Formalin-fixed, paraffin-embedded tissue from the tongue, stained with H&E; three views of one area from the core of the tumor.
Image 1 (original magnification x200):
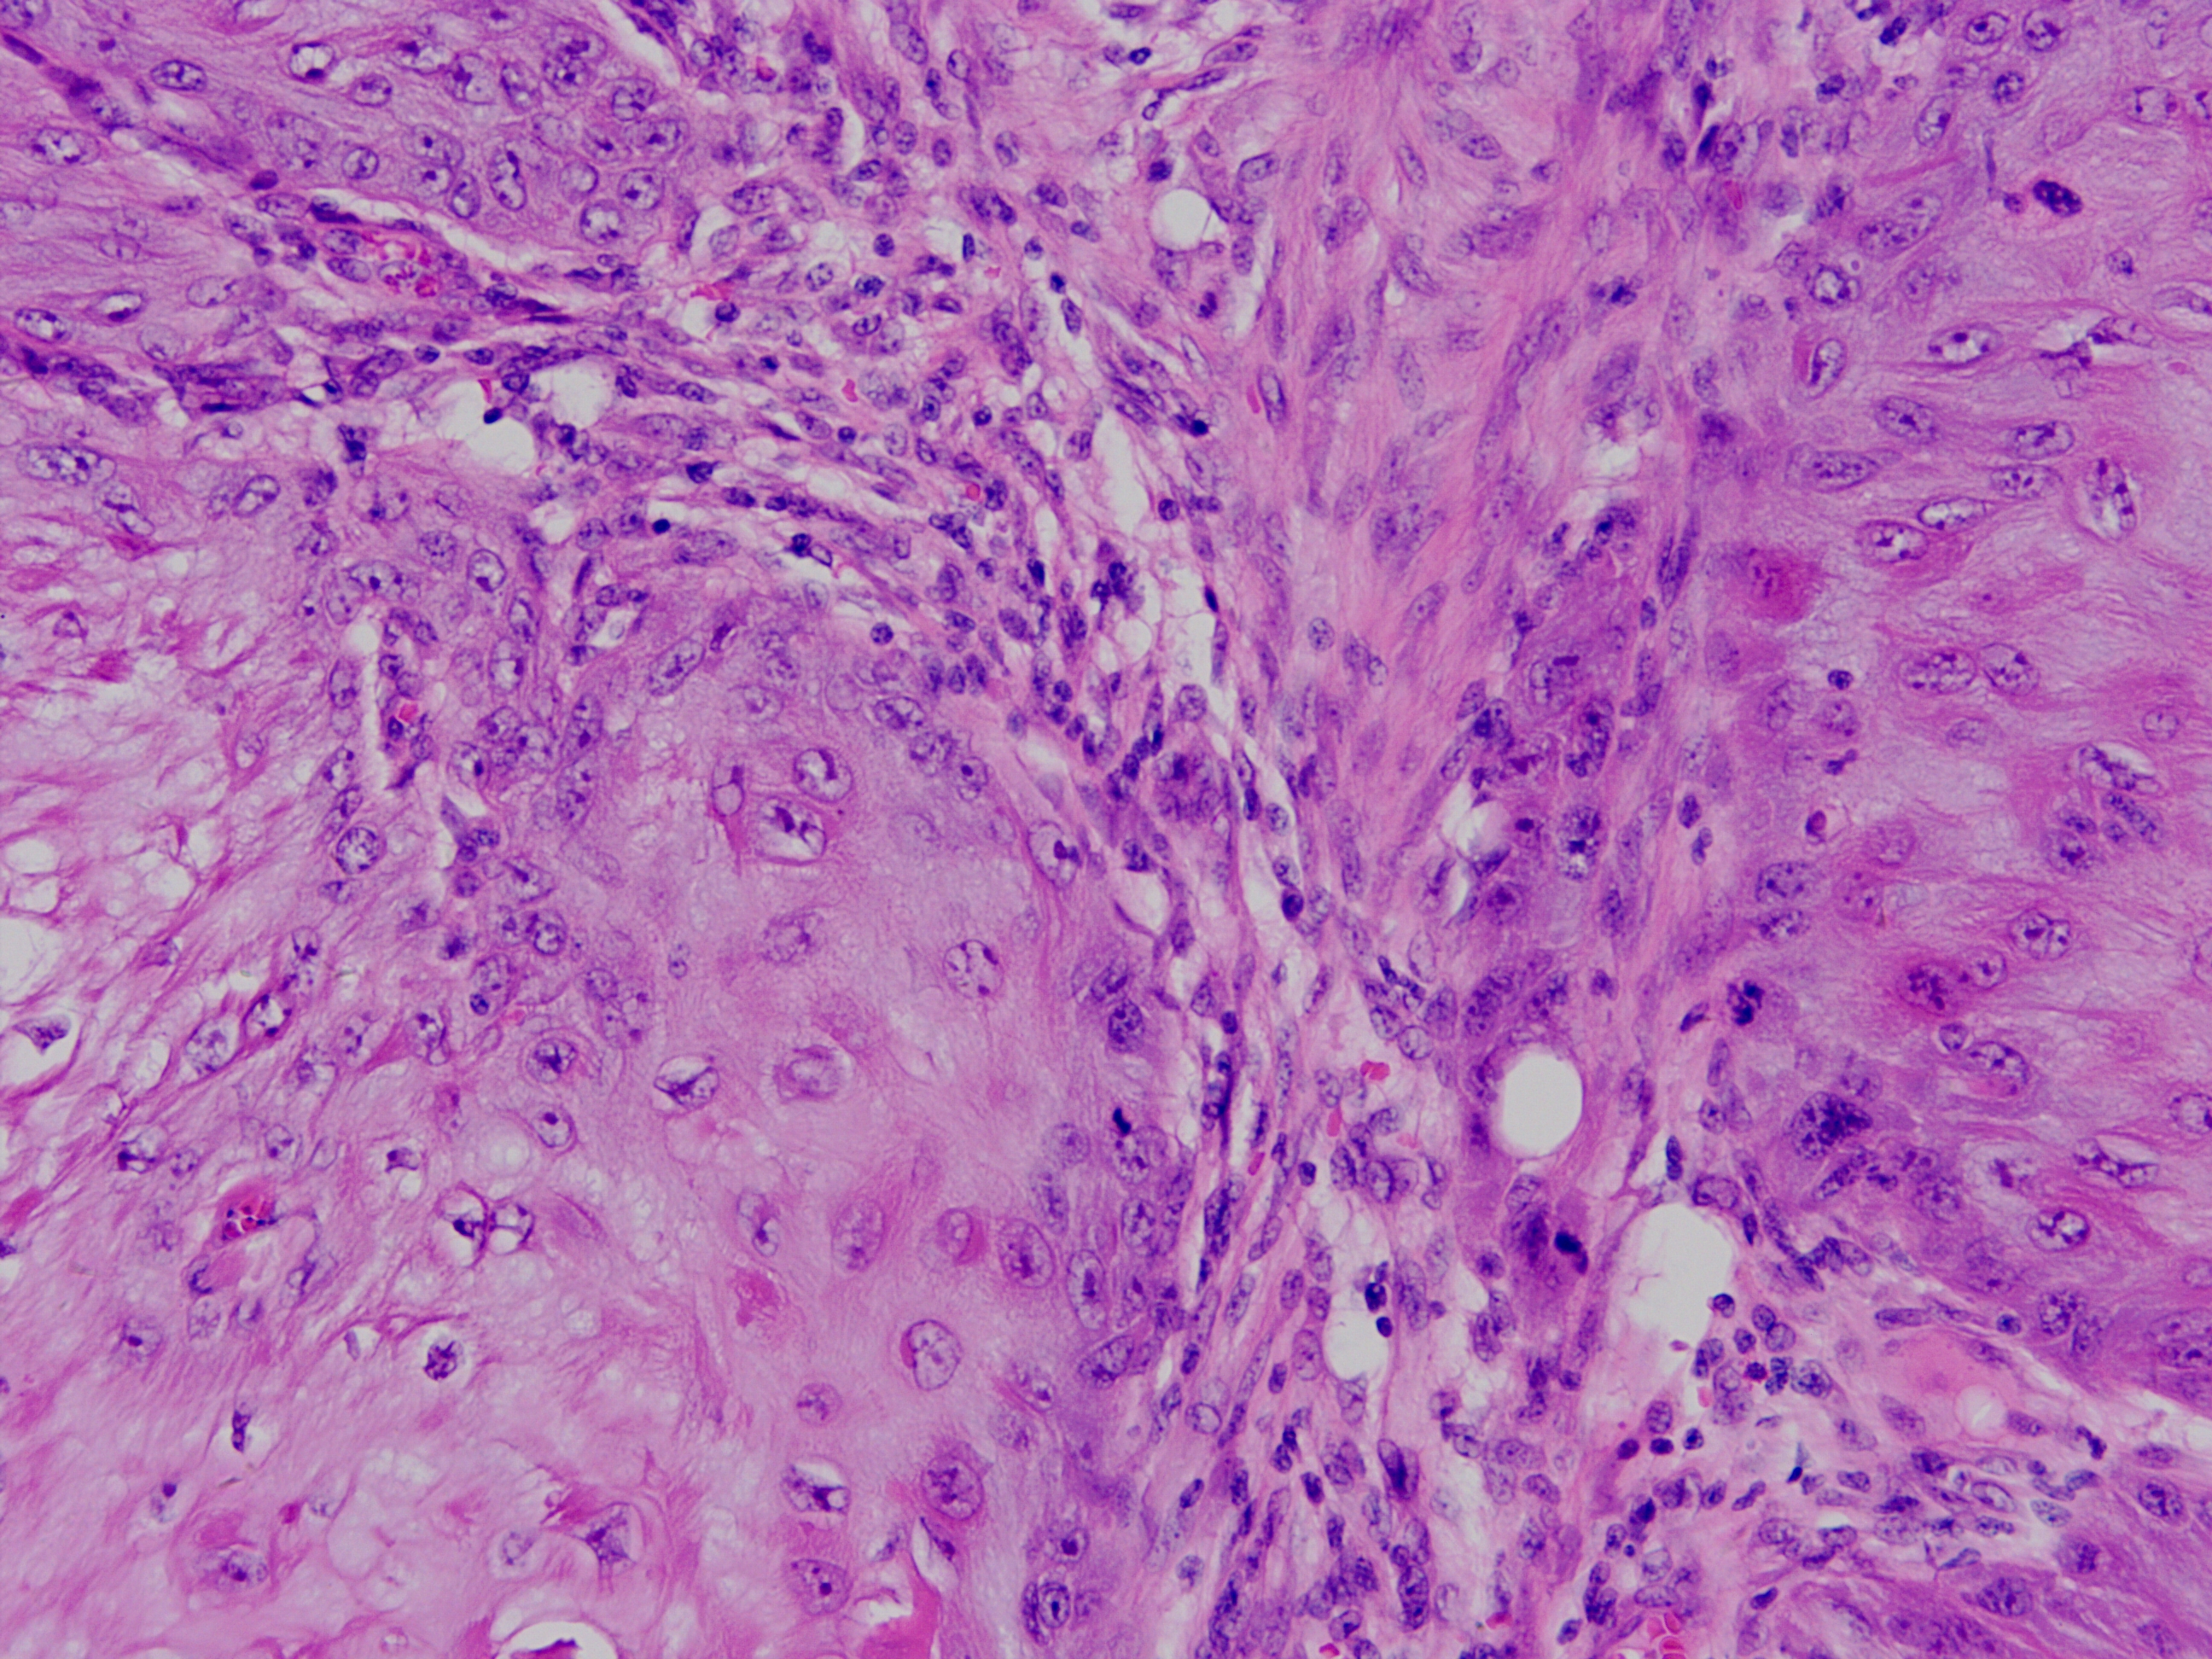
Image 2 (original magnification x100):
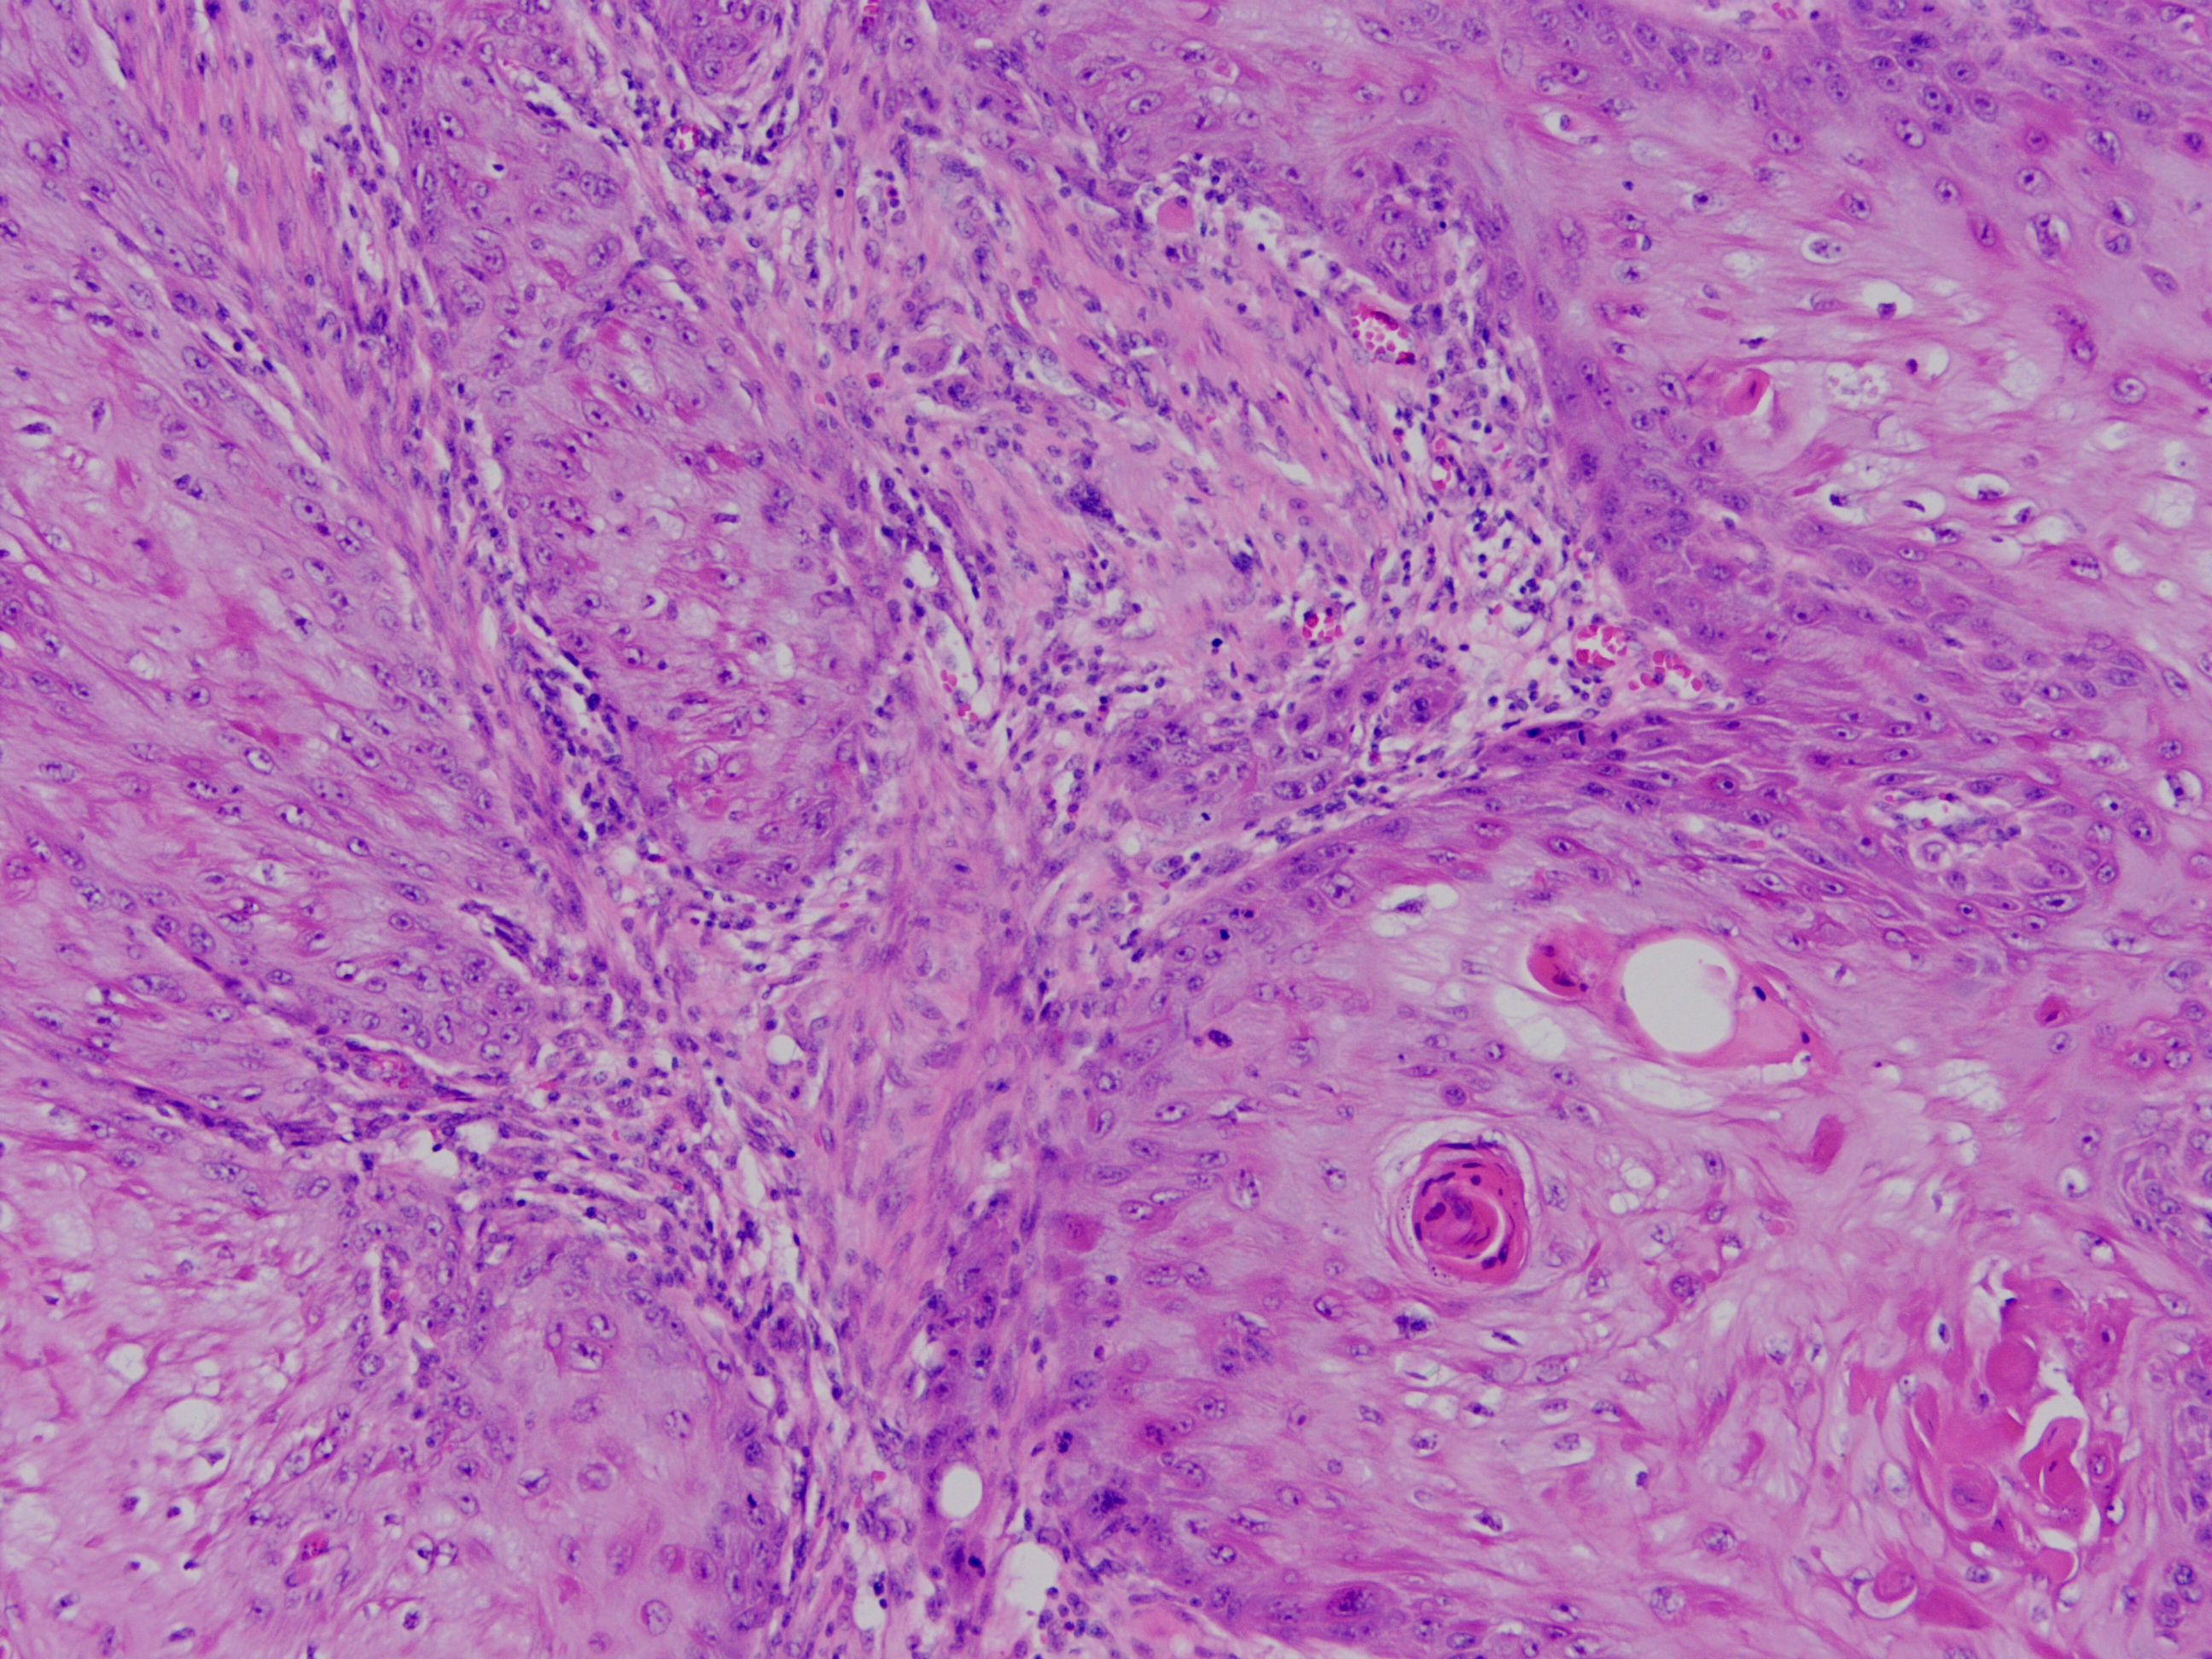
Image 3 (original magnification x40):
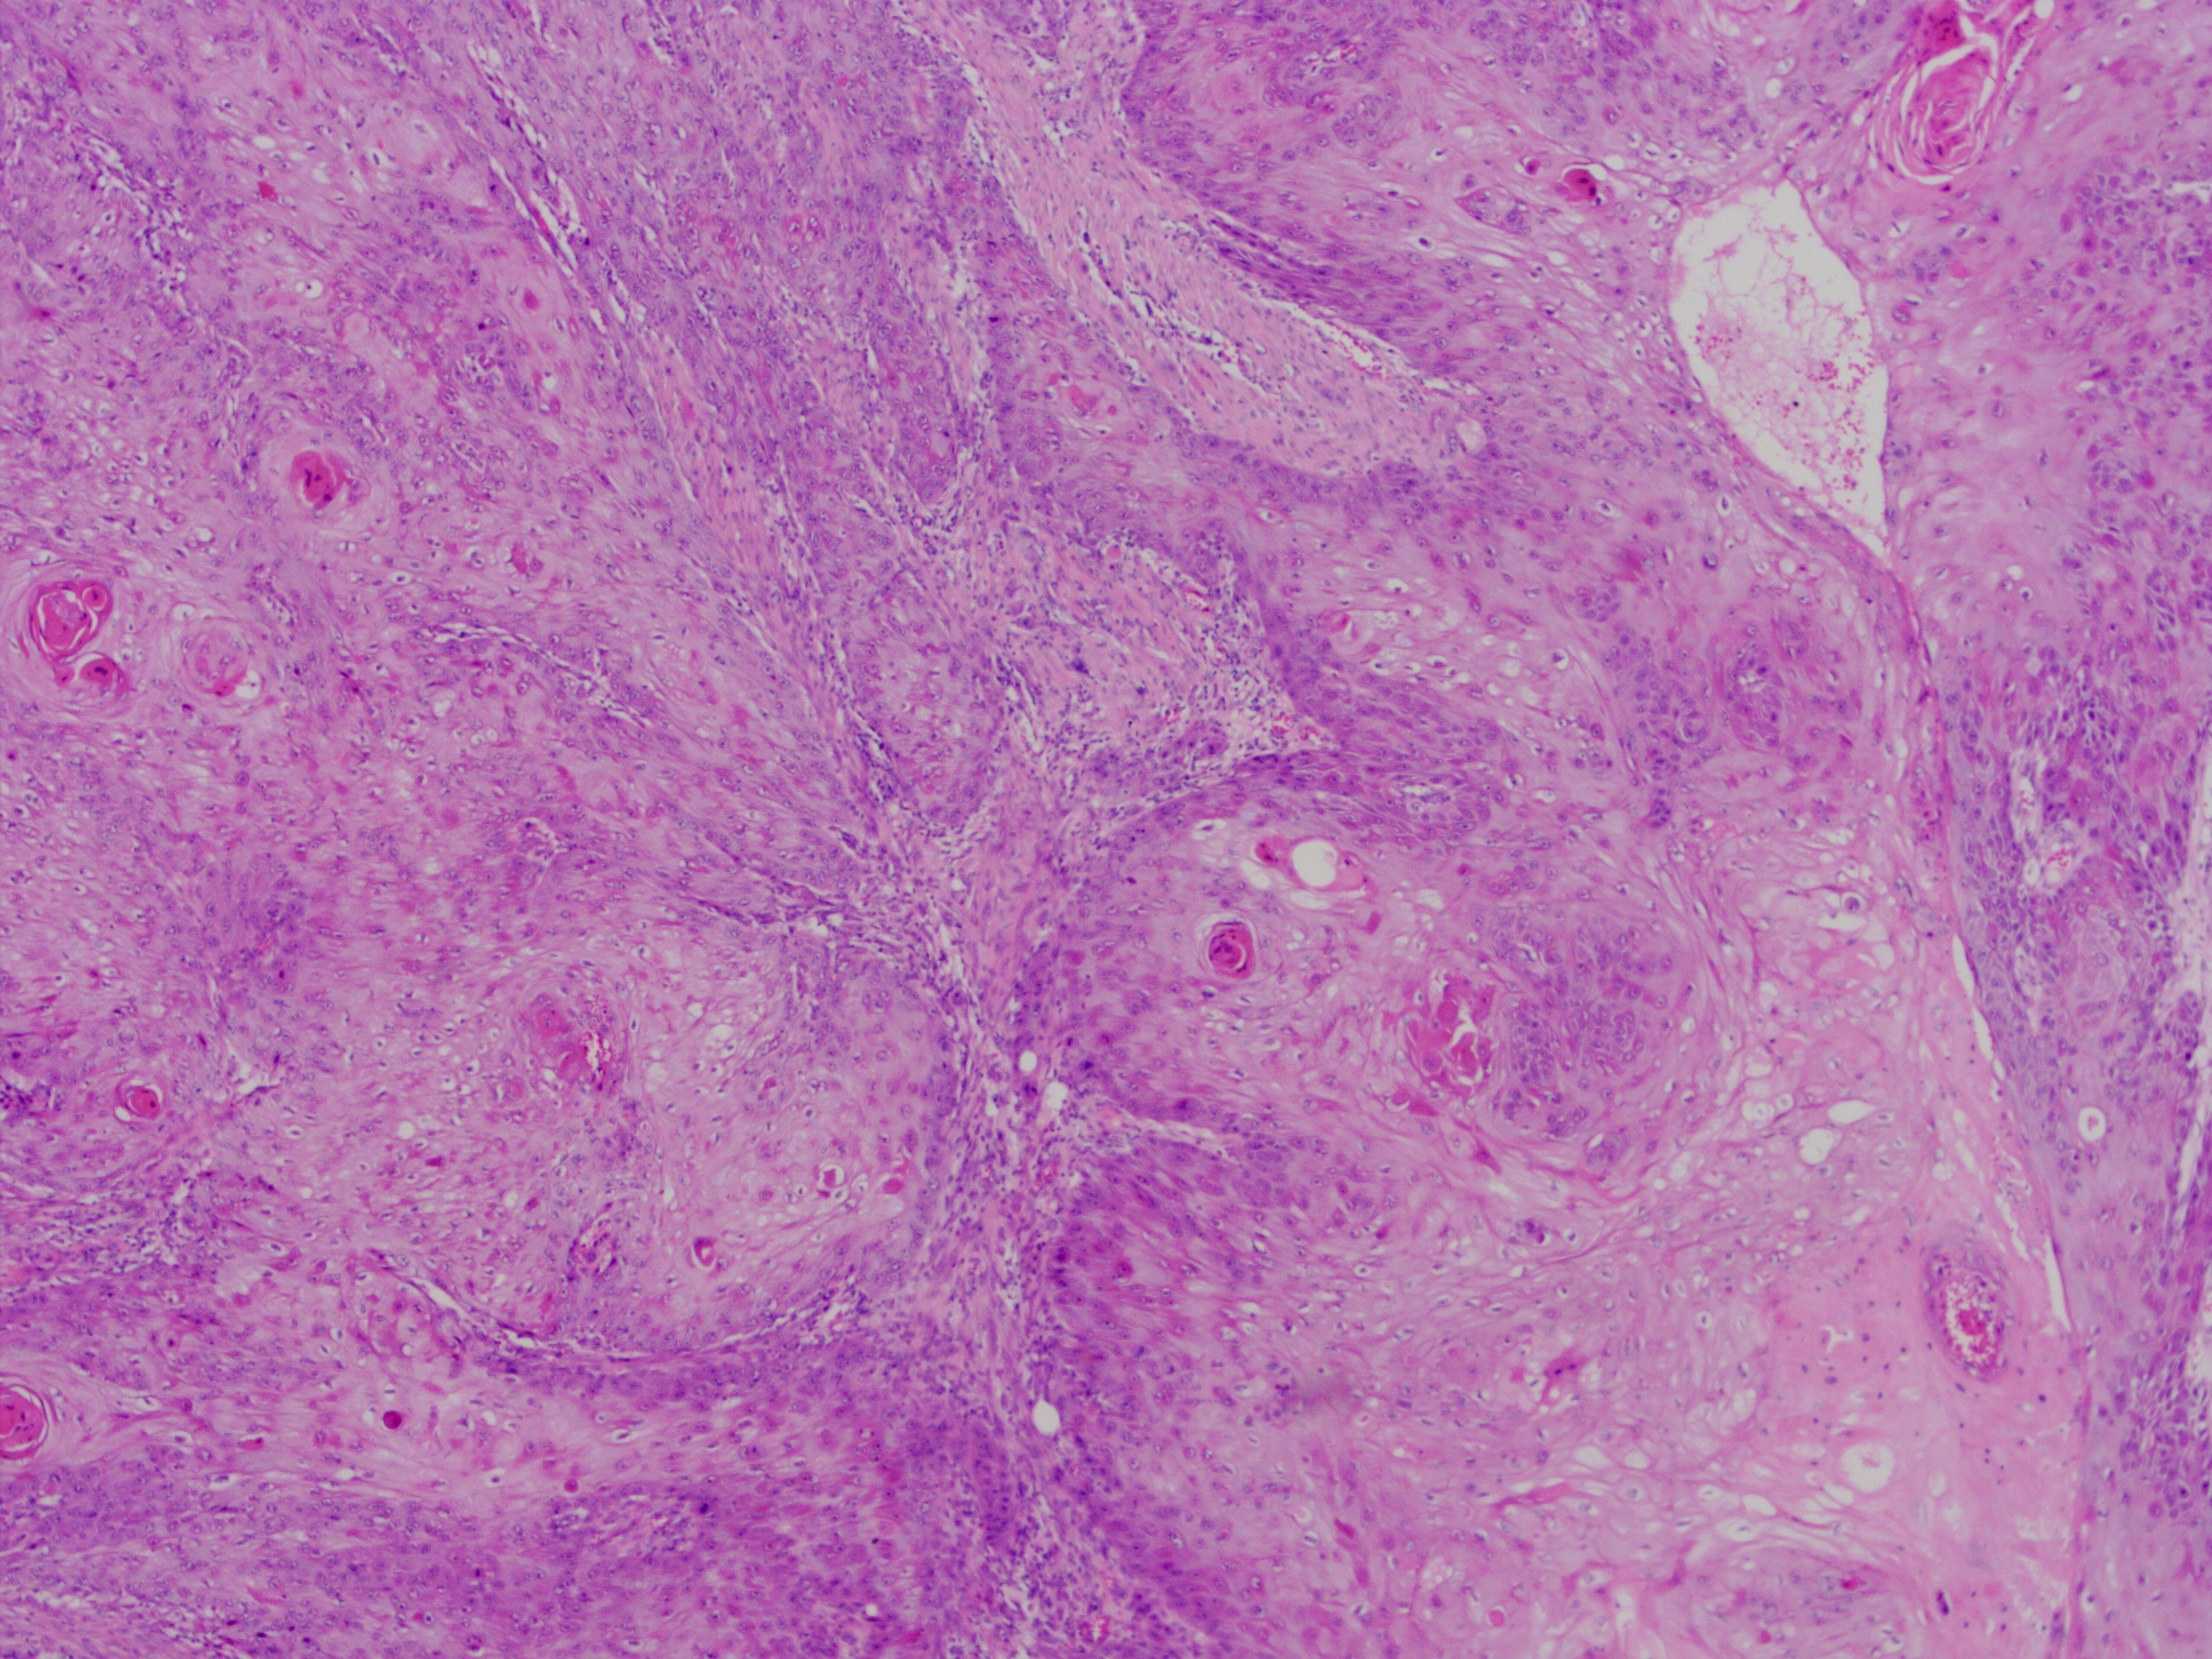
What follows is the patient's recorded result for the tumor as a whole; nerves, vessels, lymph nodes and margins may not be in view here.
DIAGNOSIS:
Squamous cell carcinoma (SCC), moderately differentiated.
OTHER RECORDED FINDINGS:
No evidence of vascular invasion, perineural invasion (PNI) or regional lymph node metastasis is recorded. The record gives the surgical margin as clear of tumor.